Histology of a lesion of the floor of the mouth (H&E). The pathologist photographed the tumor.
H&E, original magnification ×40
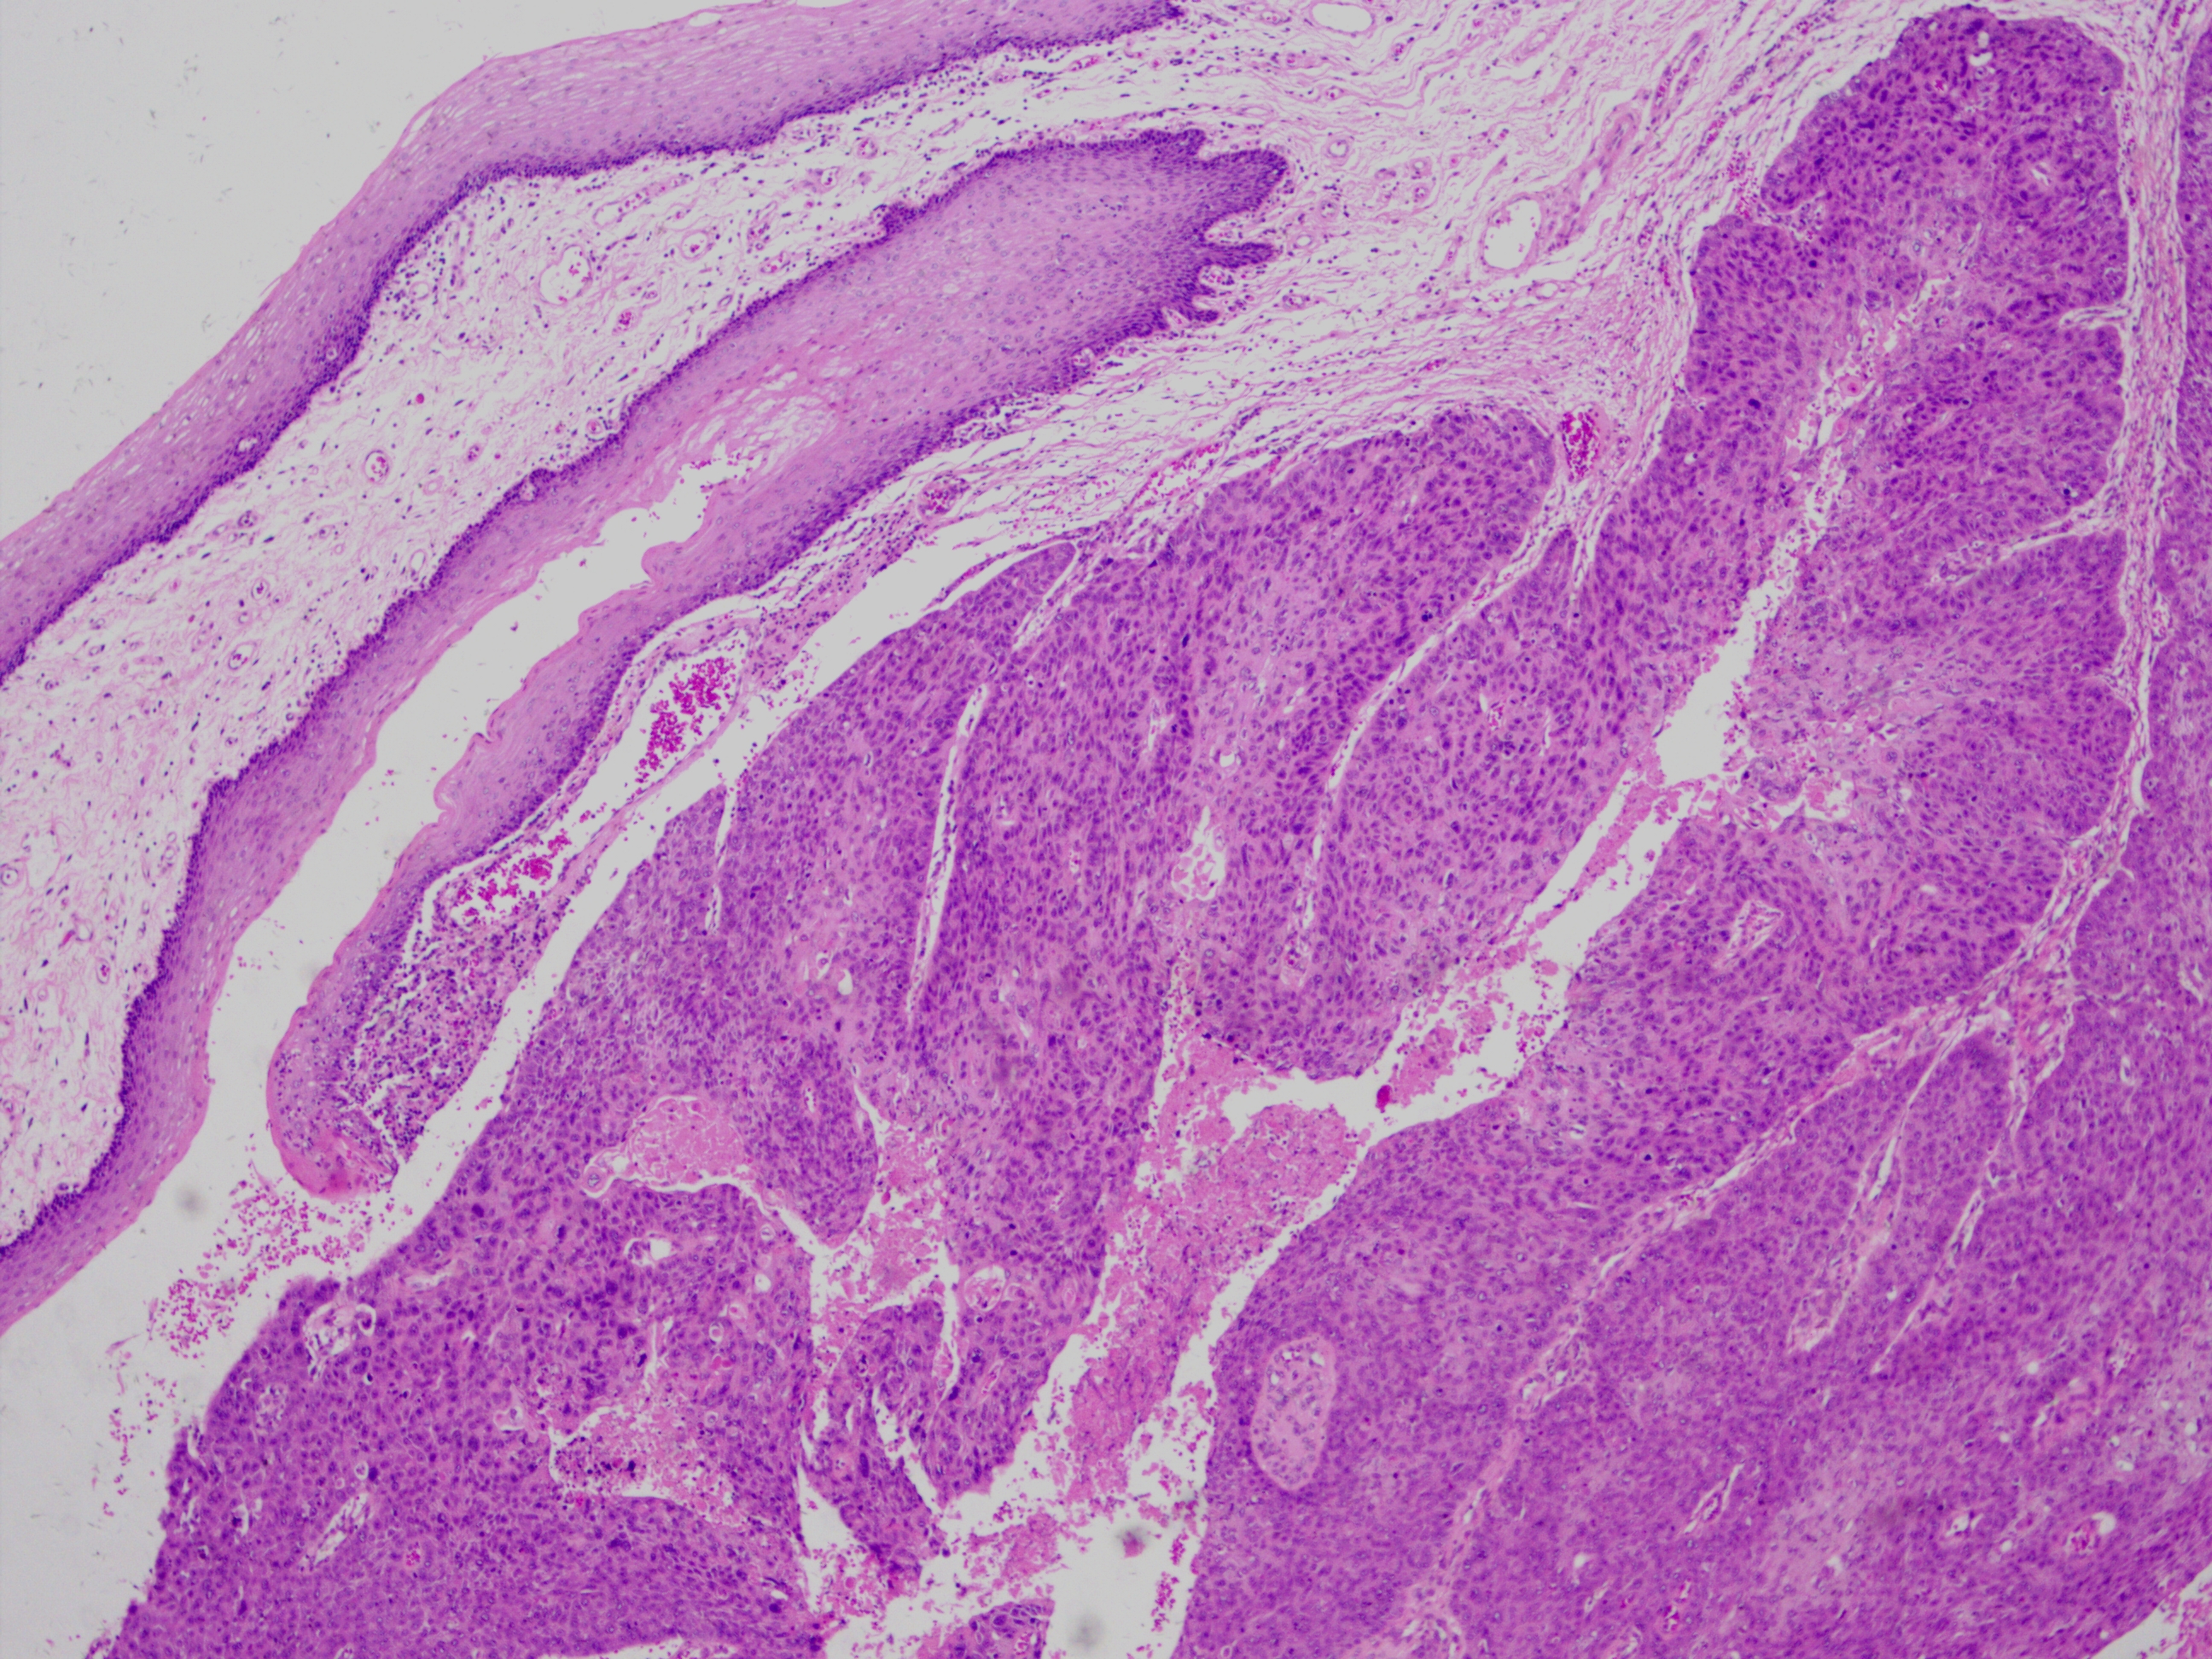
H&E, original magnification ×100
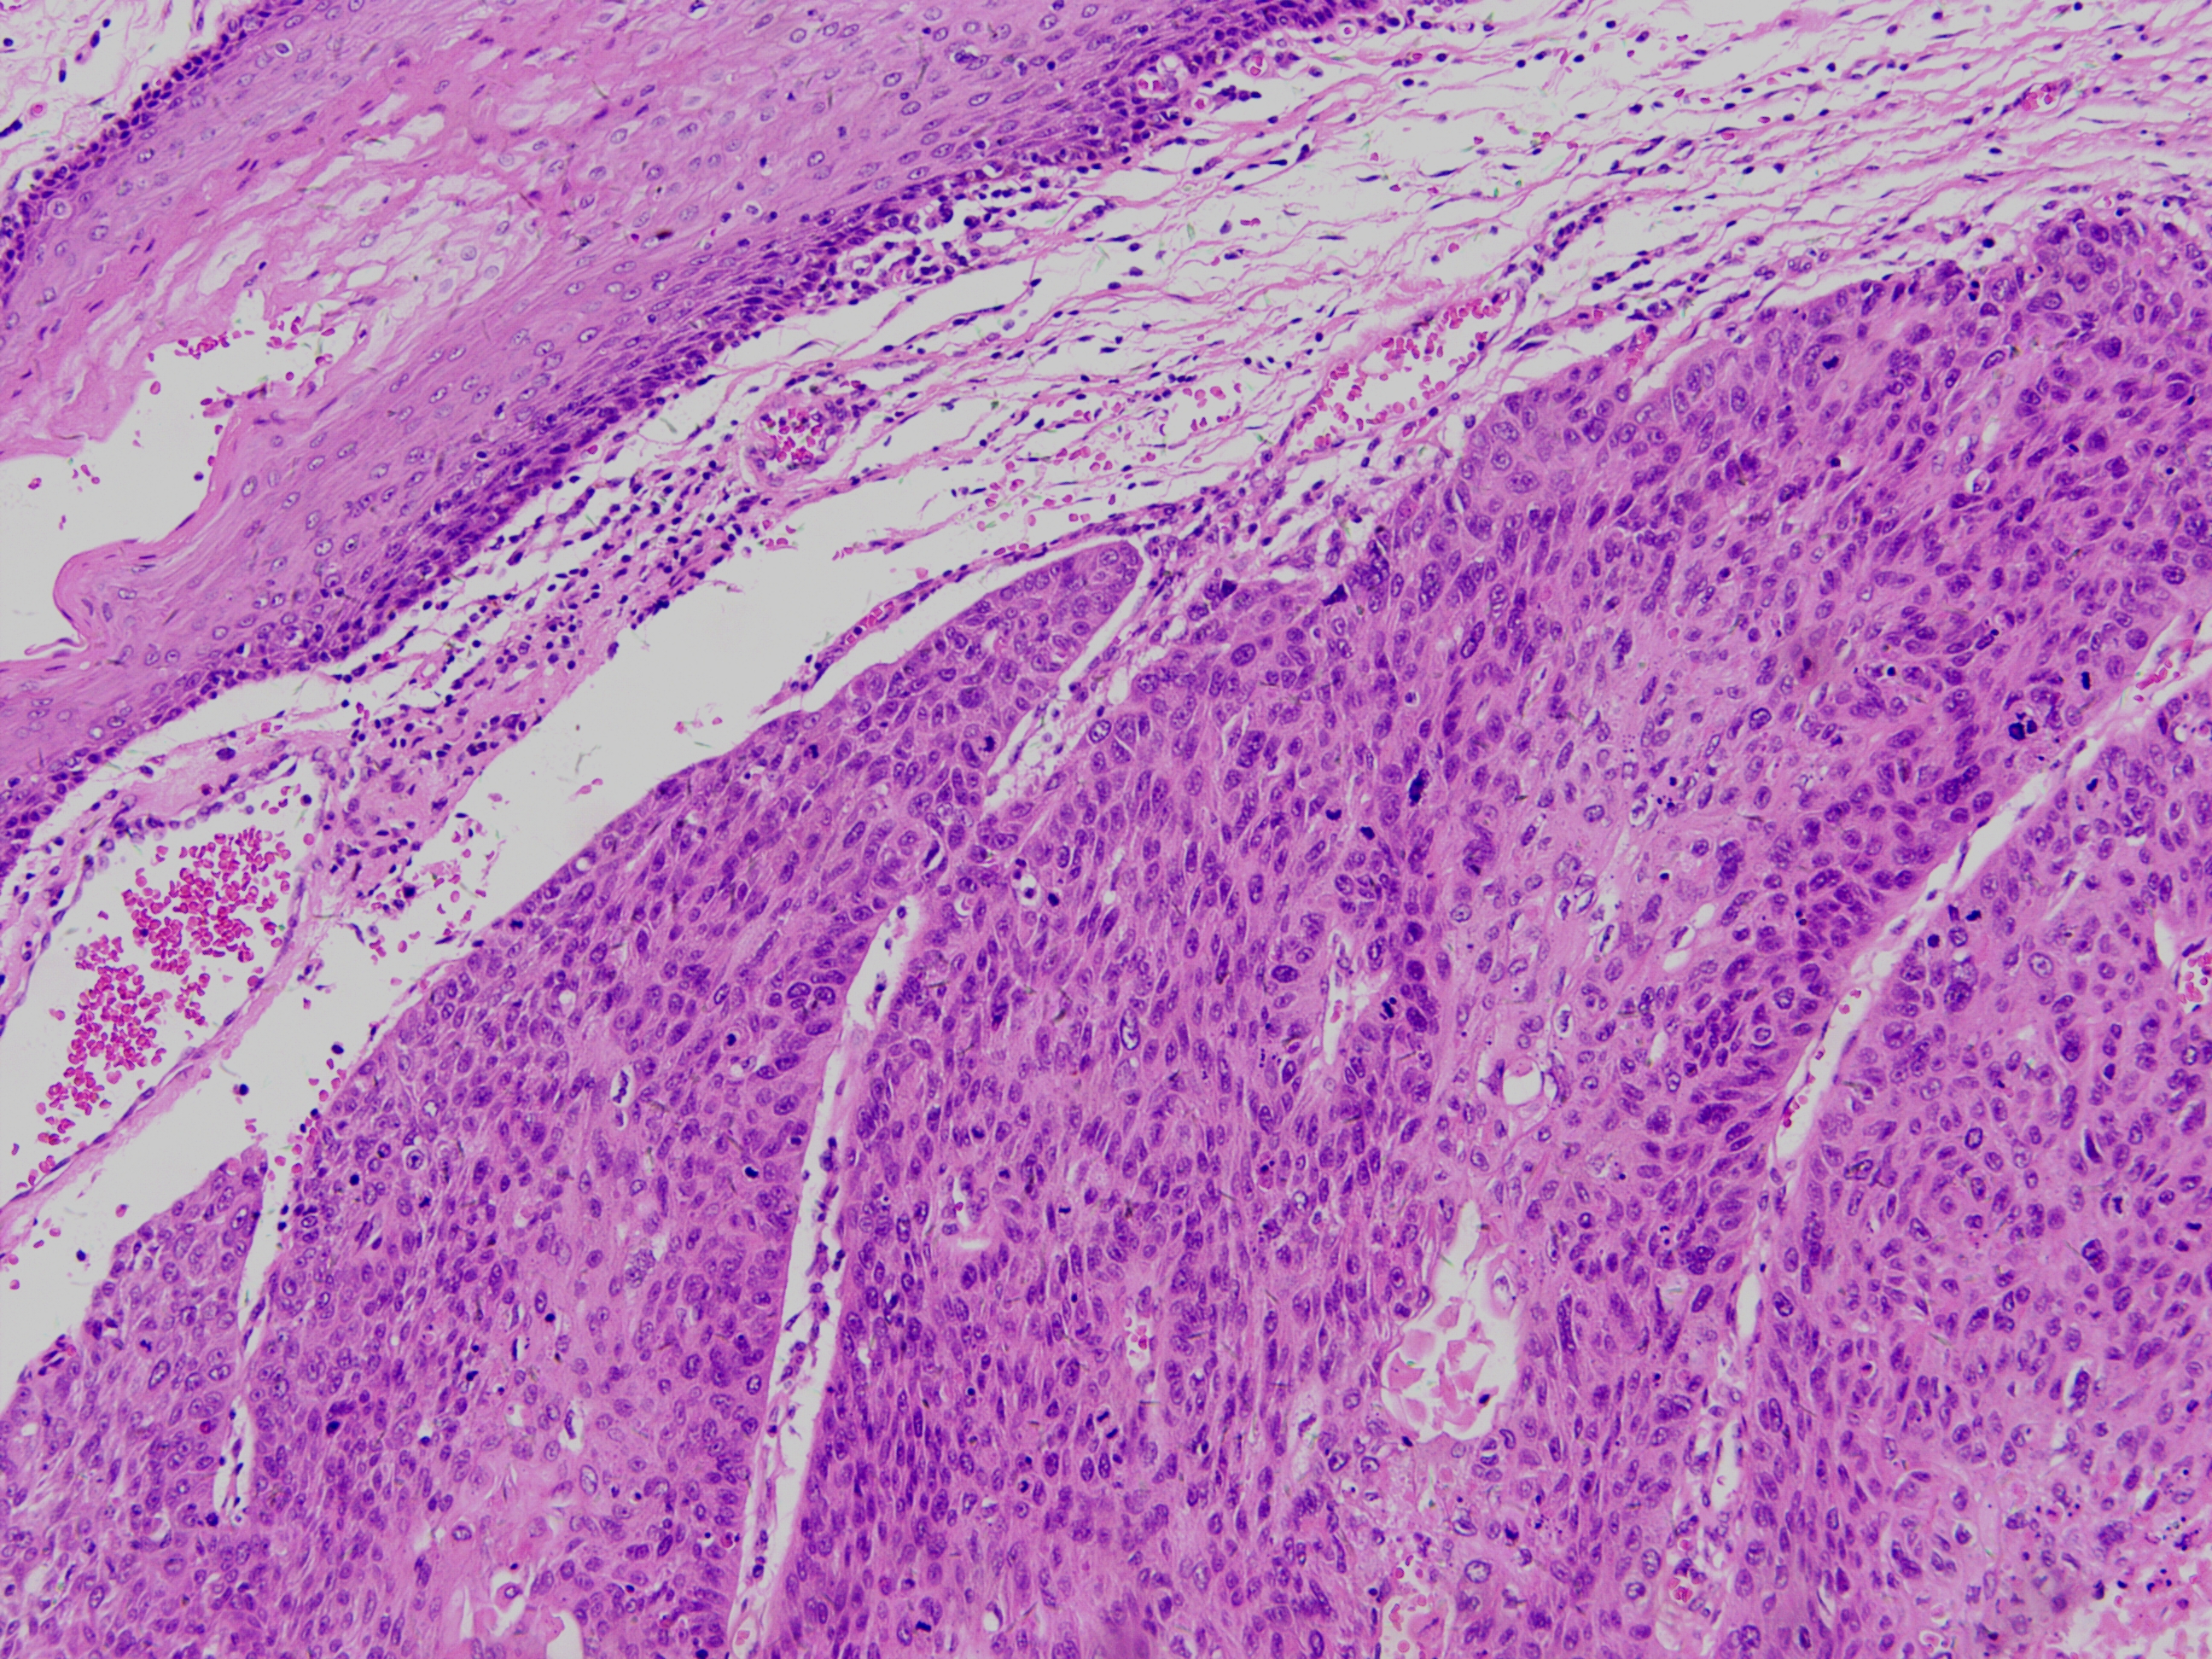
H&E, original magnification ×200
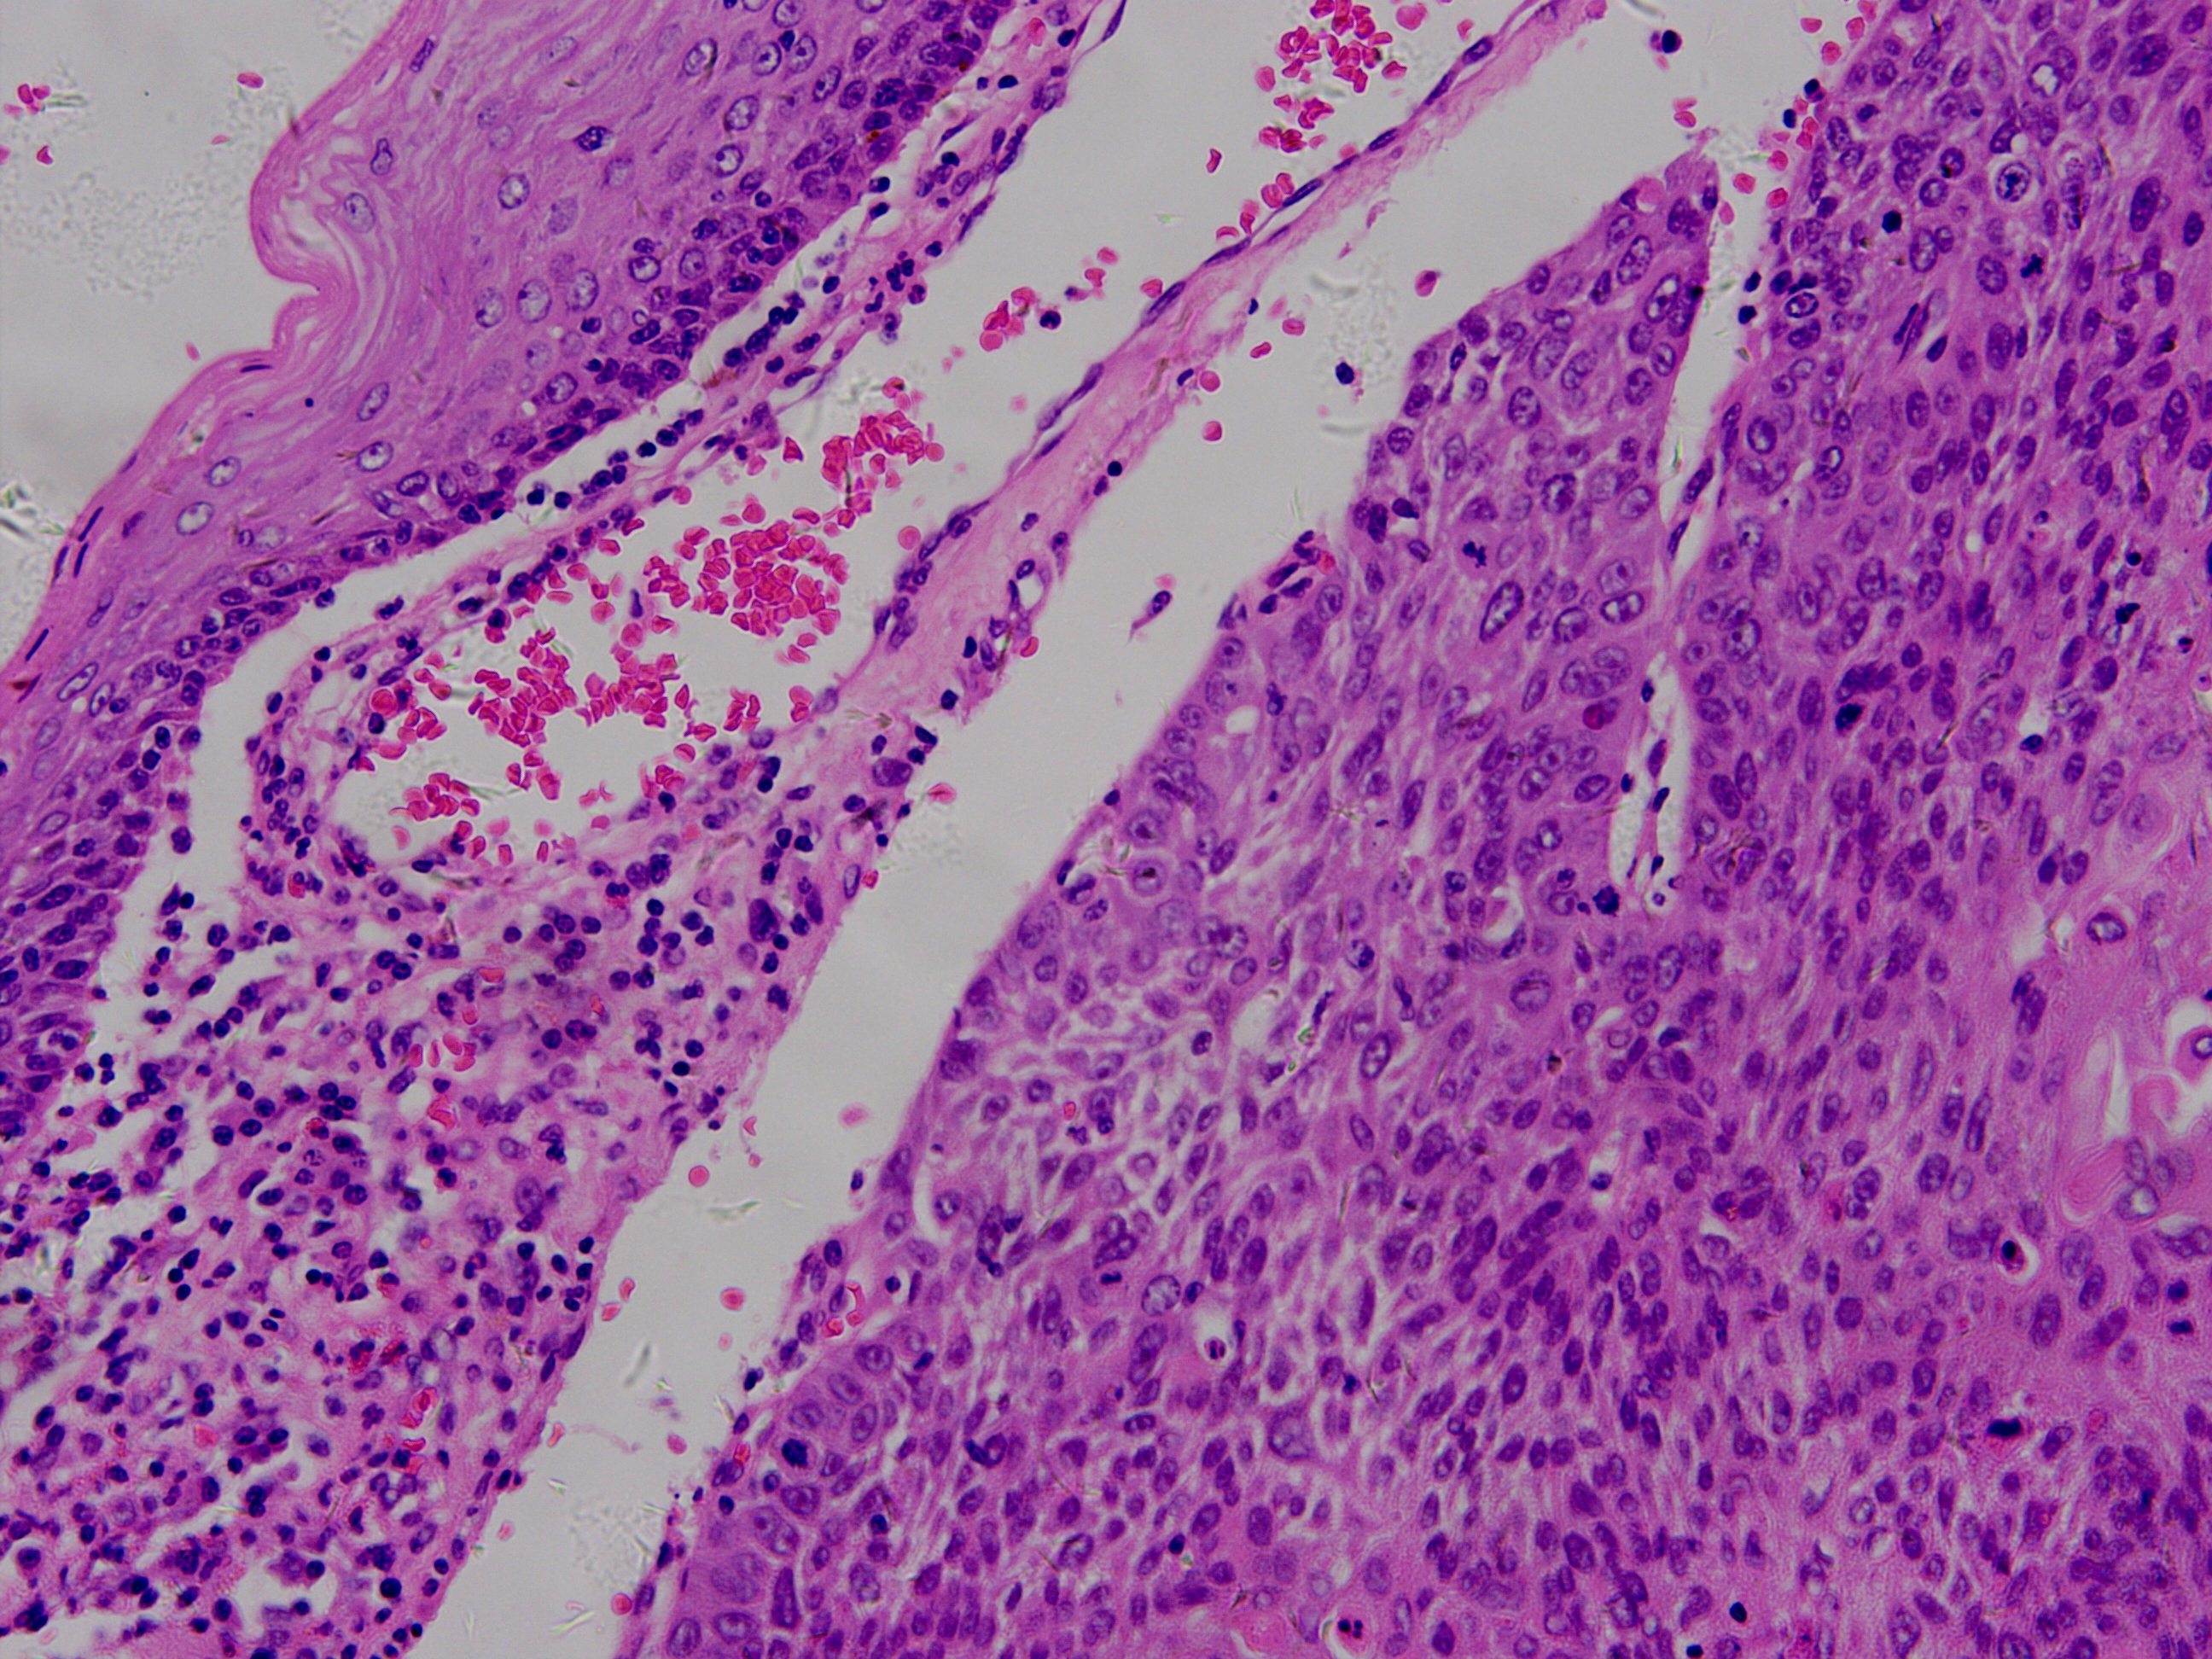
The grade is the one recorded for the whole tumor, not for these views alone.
The diagnosis is squamous cell carcinoma, moderately differentiated.